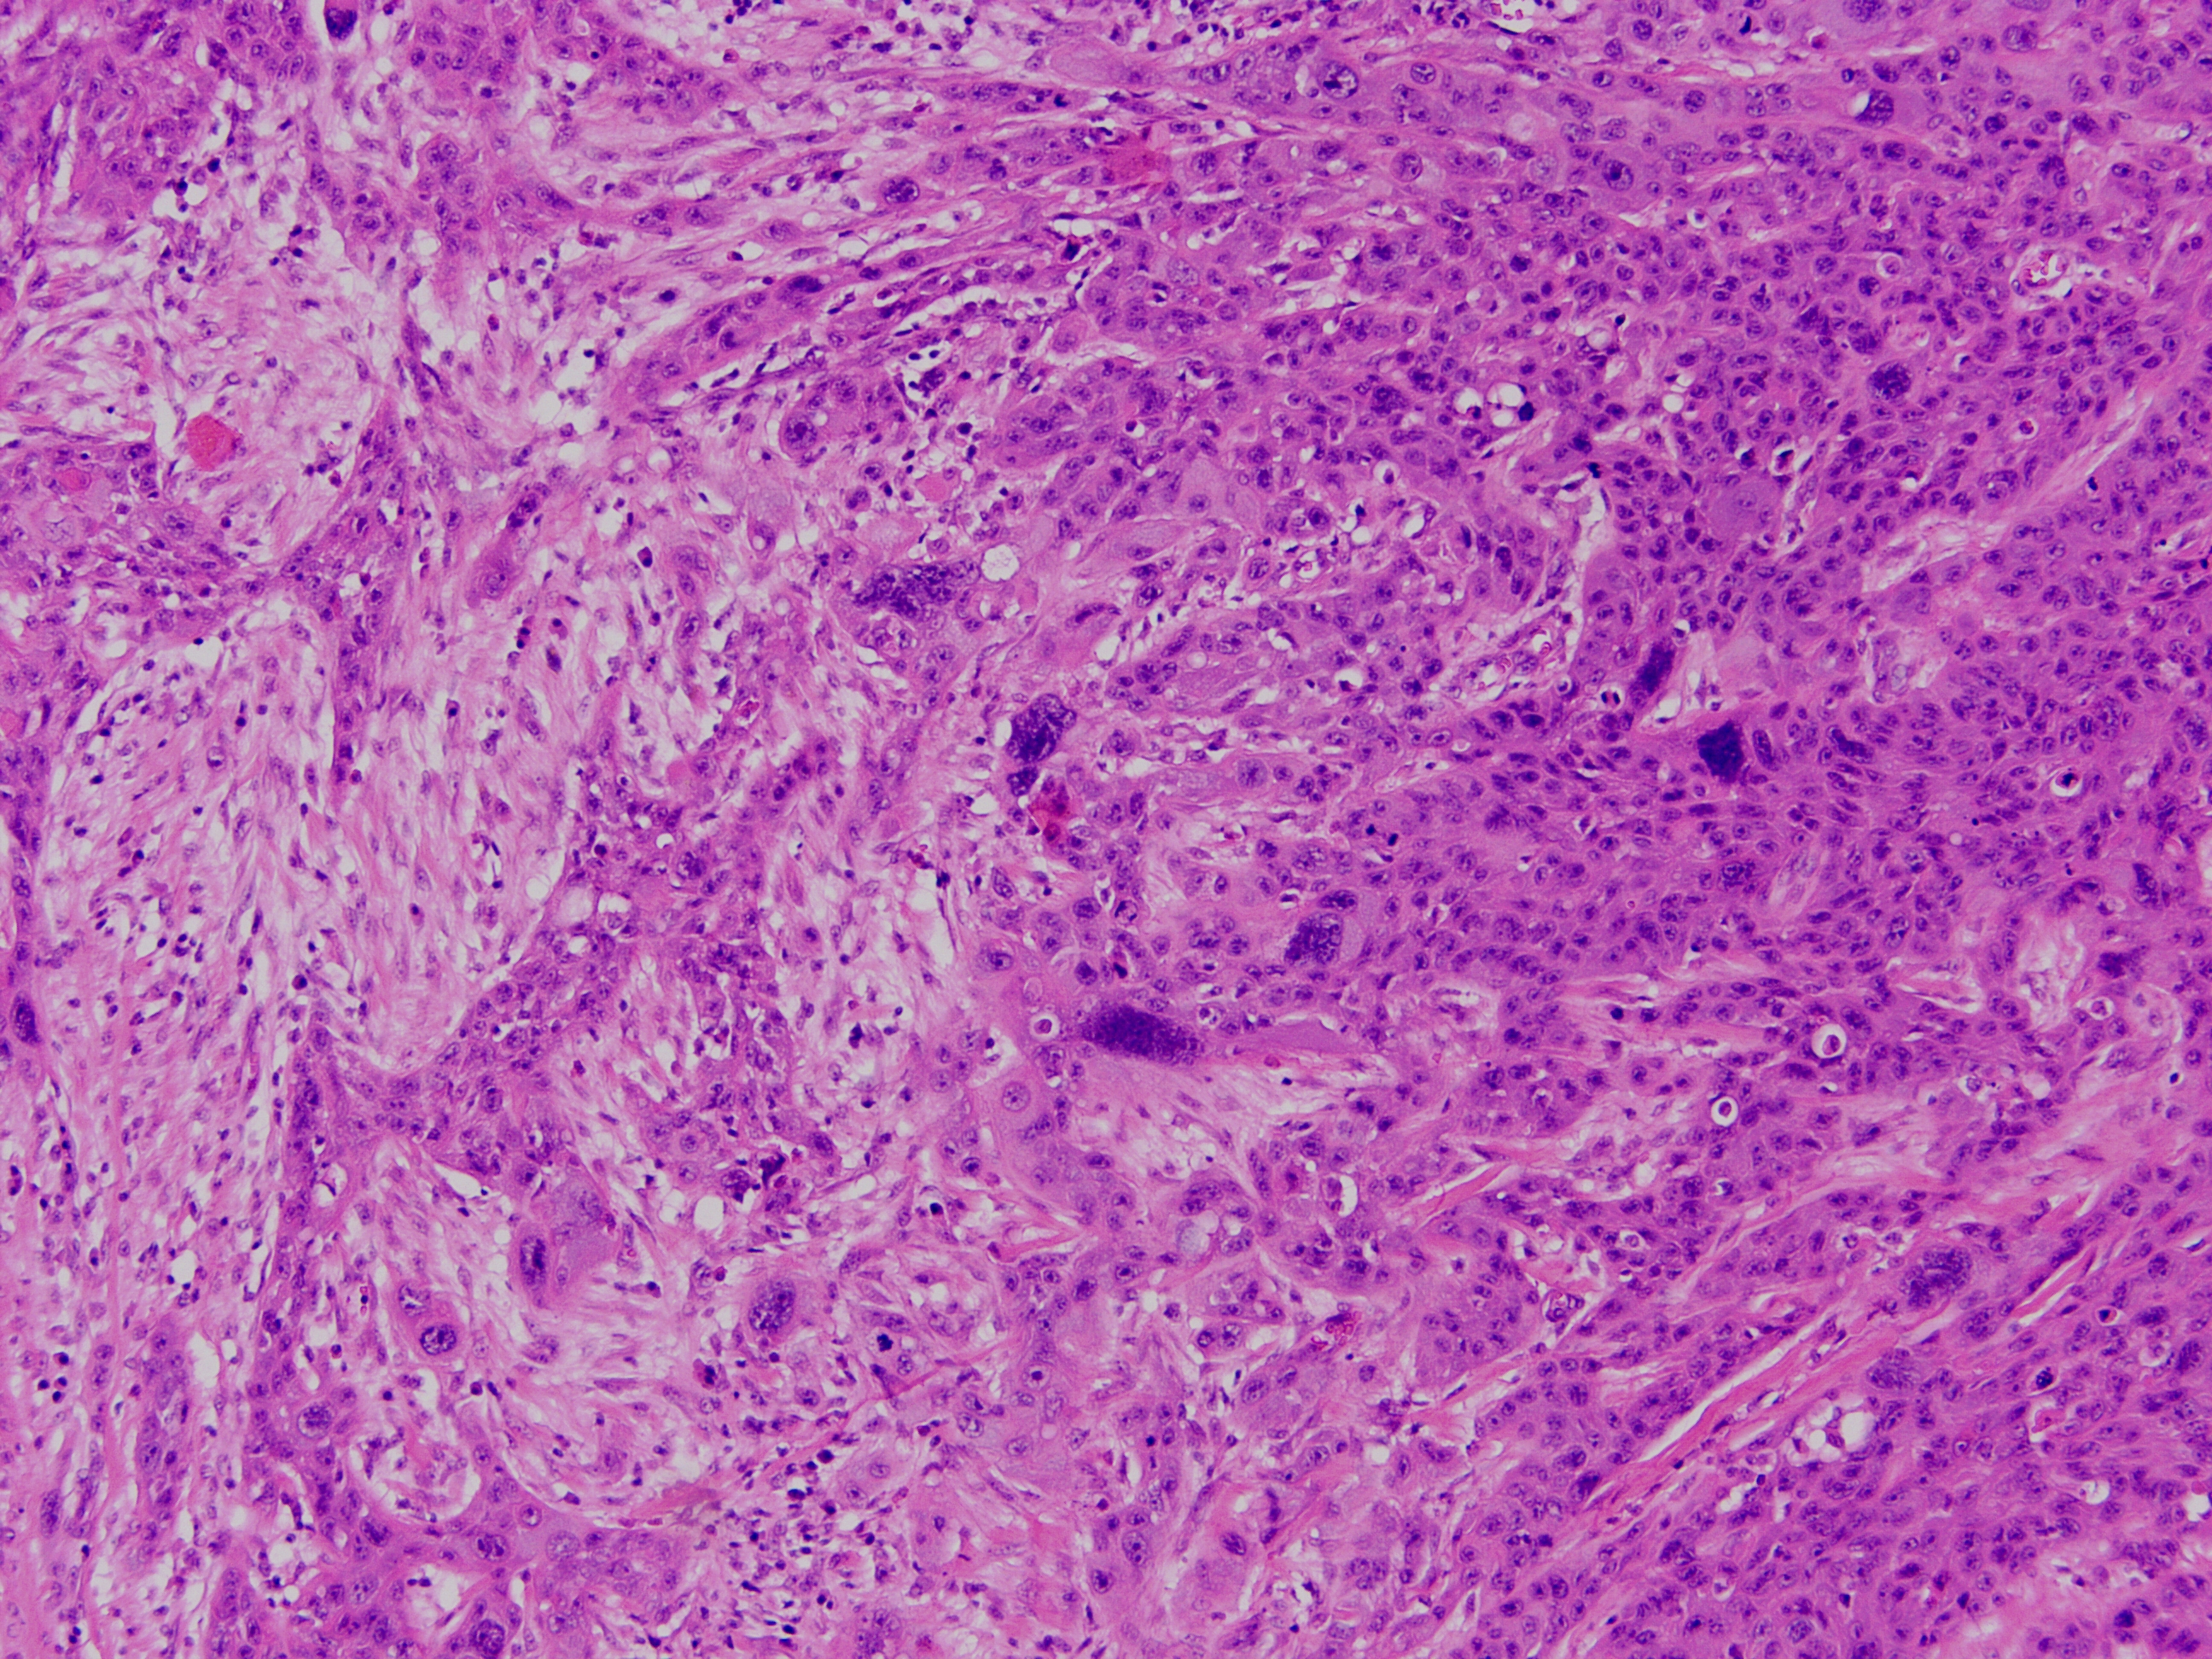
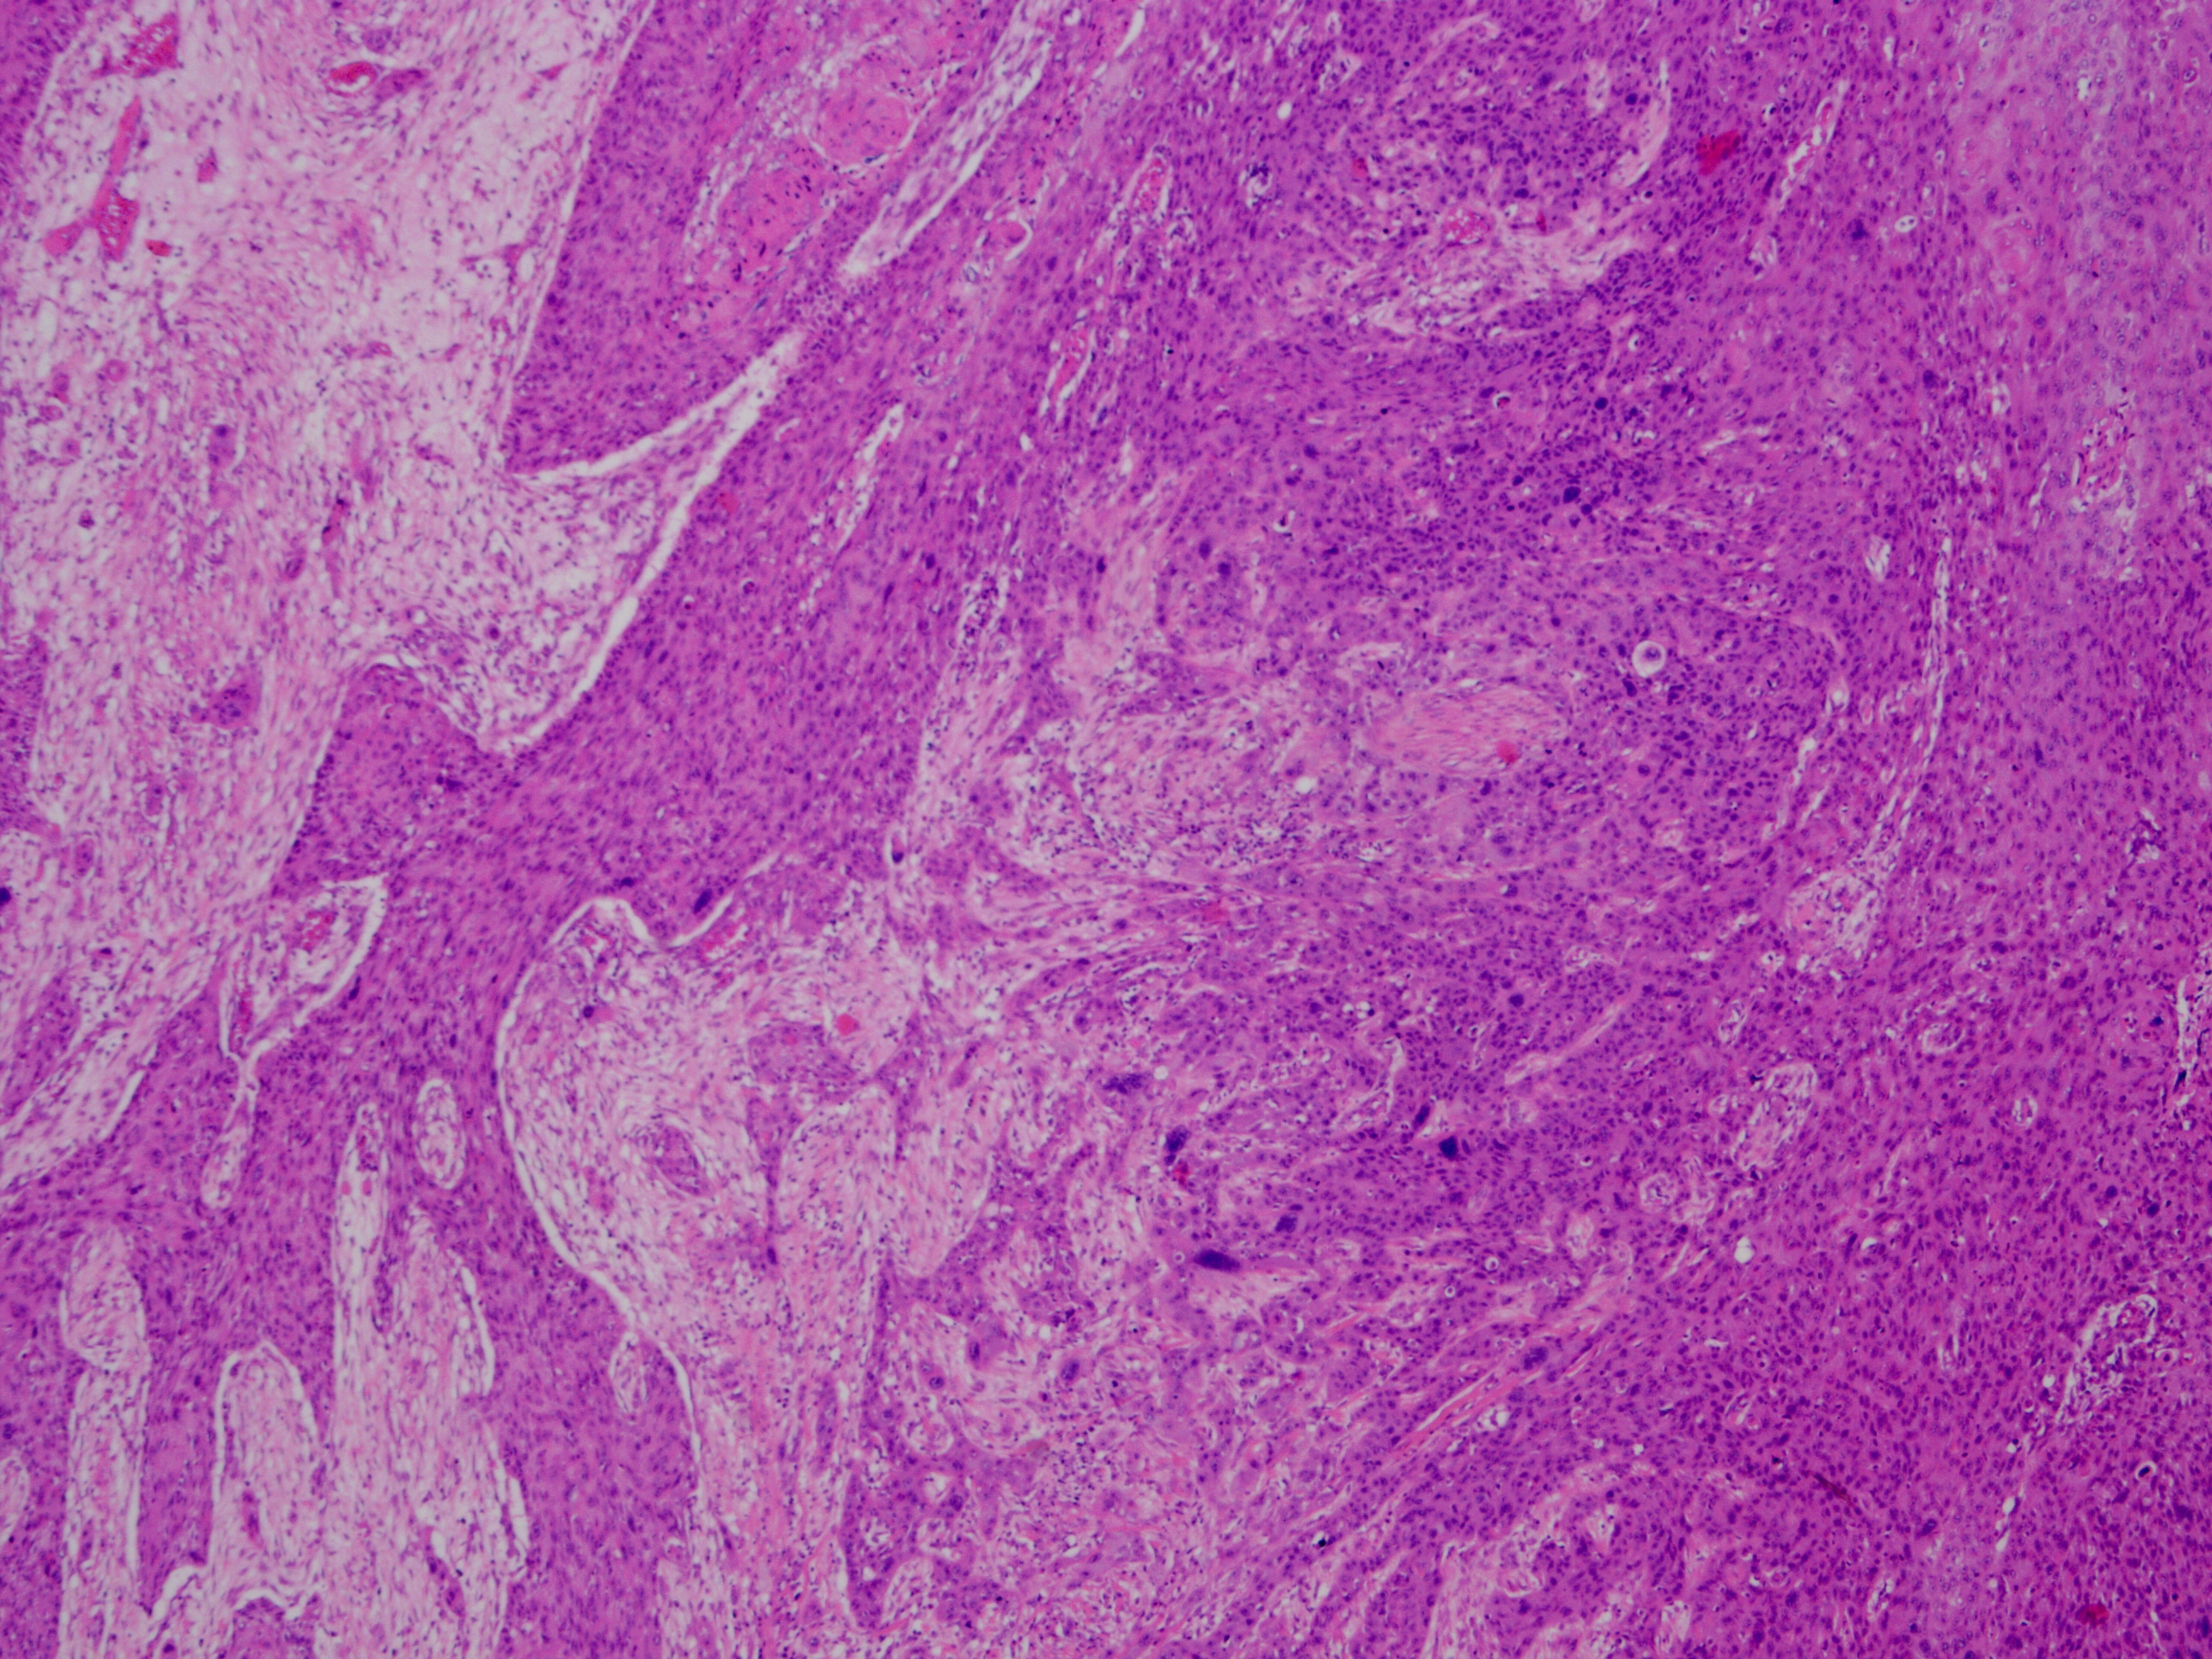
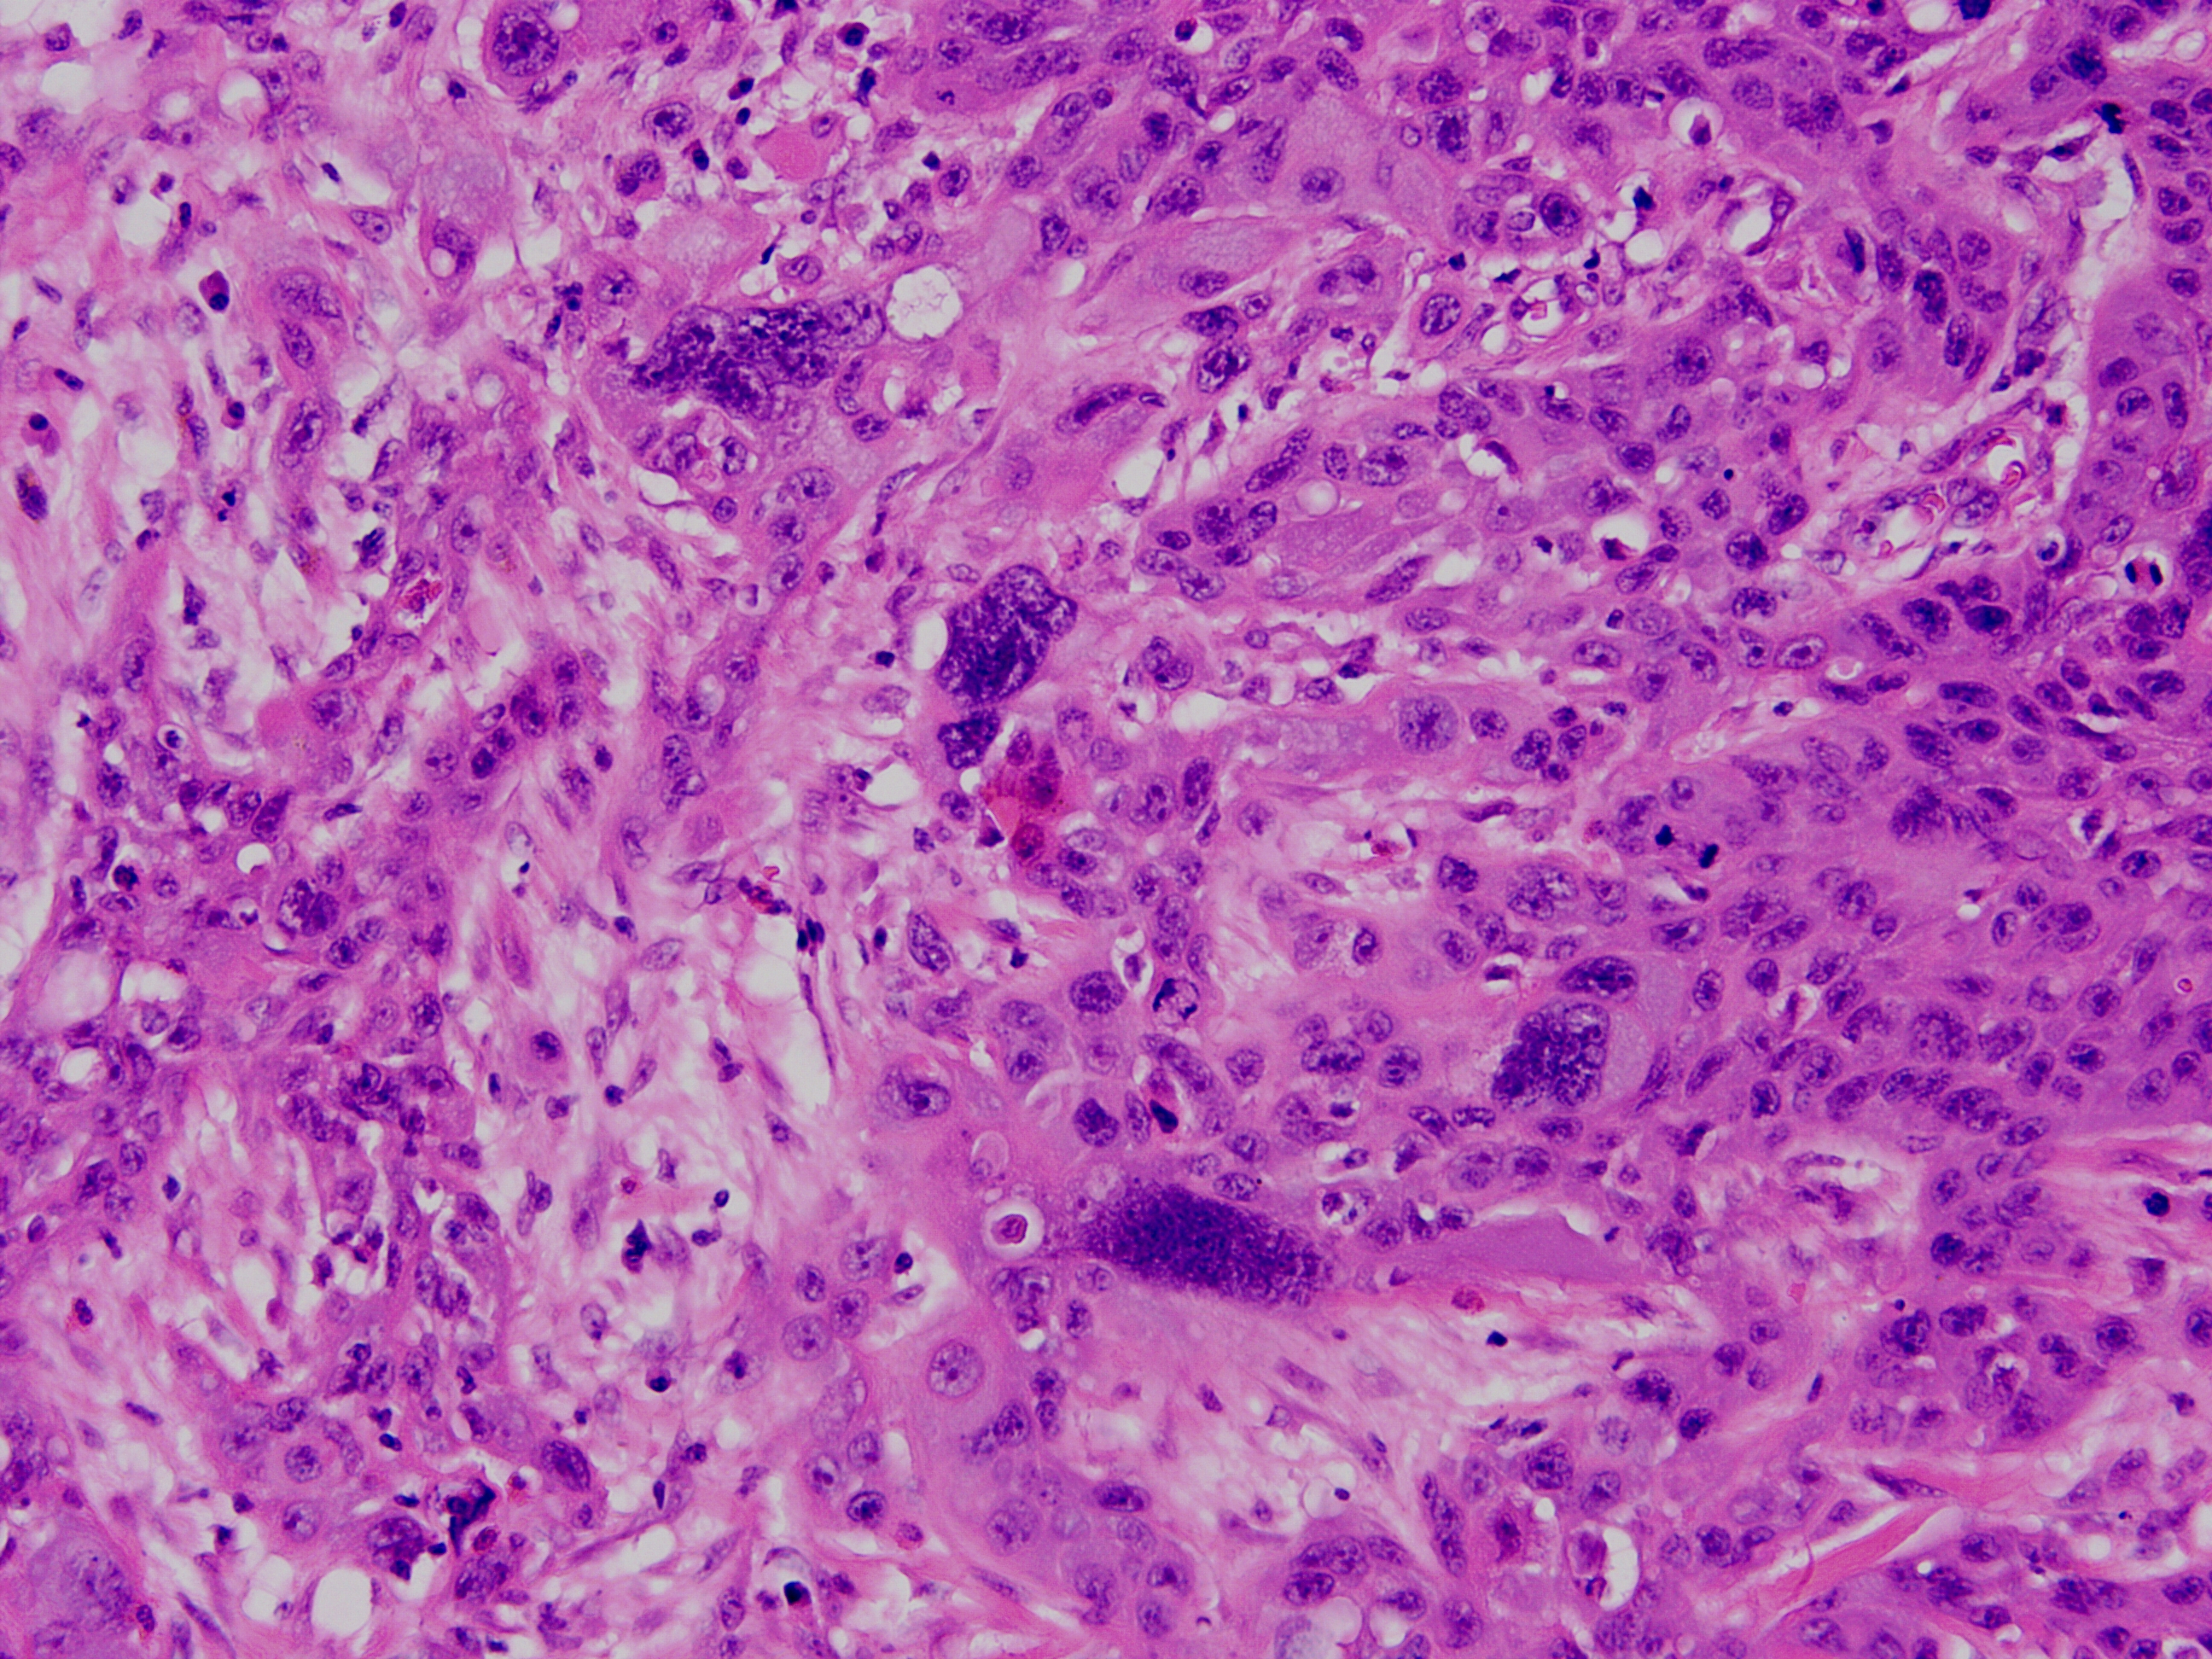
Hematoxylin and eosin section from the inner cheek, with the central part of the tumor photographed through the microscope at total magnifications of 100×, 40× and 200×, in that order.
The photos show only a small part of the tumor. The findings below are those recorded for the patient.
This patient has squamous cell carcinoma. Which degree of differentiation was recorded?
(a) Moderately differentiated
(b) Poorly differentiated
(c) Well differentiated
Moderately differentiated (option a).
The patient's record lists perineural invasion and metastasis to head and neck lymph nodes. There is no record of vascular invasion. The surgical margin was negative.